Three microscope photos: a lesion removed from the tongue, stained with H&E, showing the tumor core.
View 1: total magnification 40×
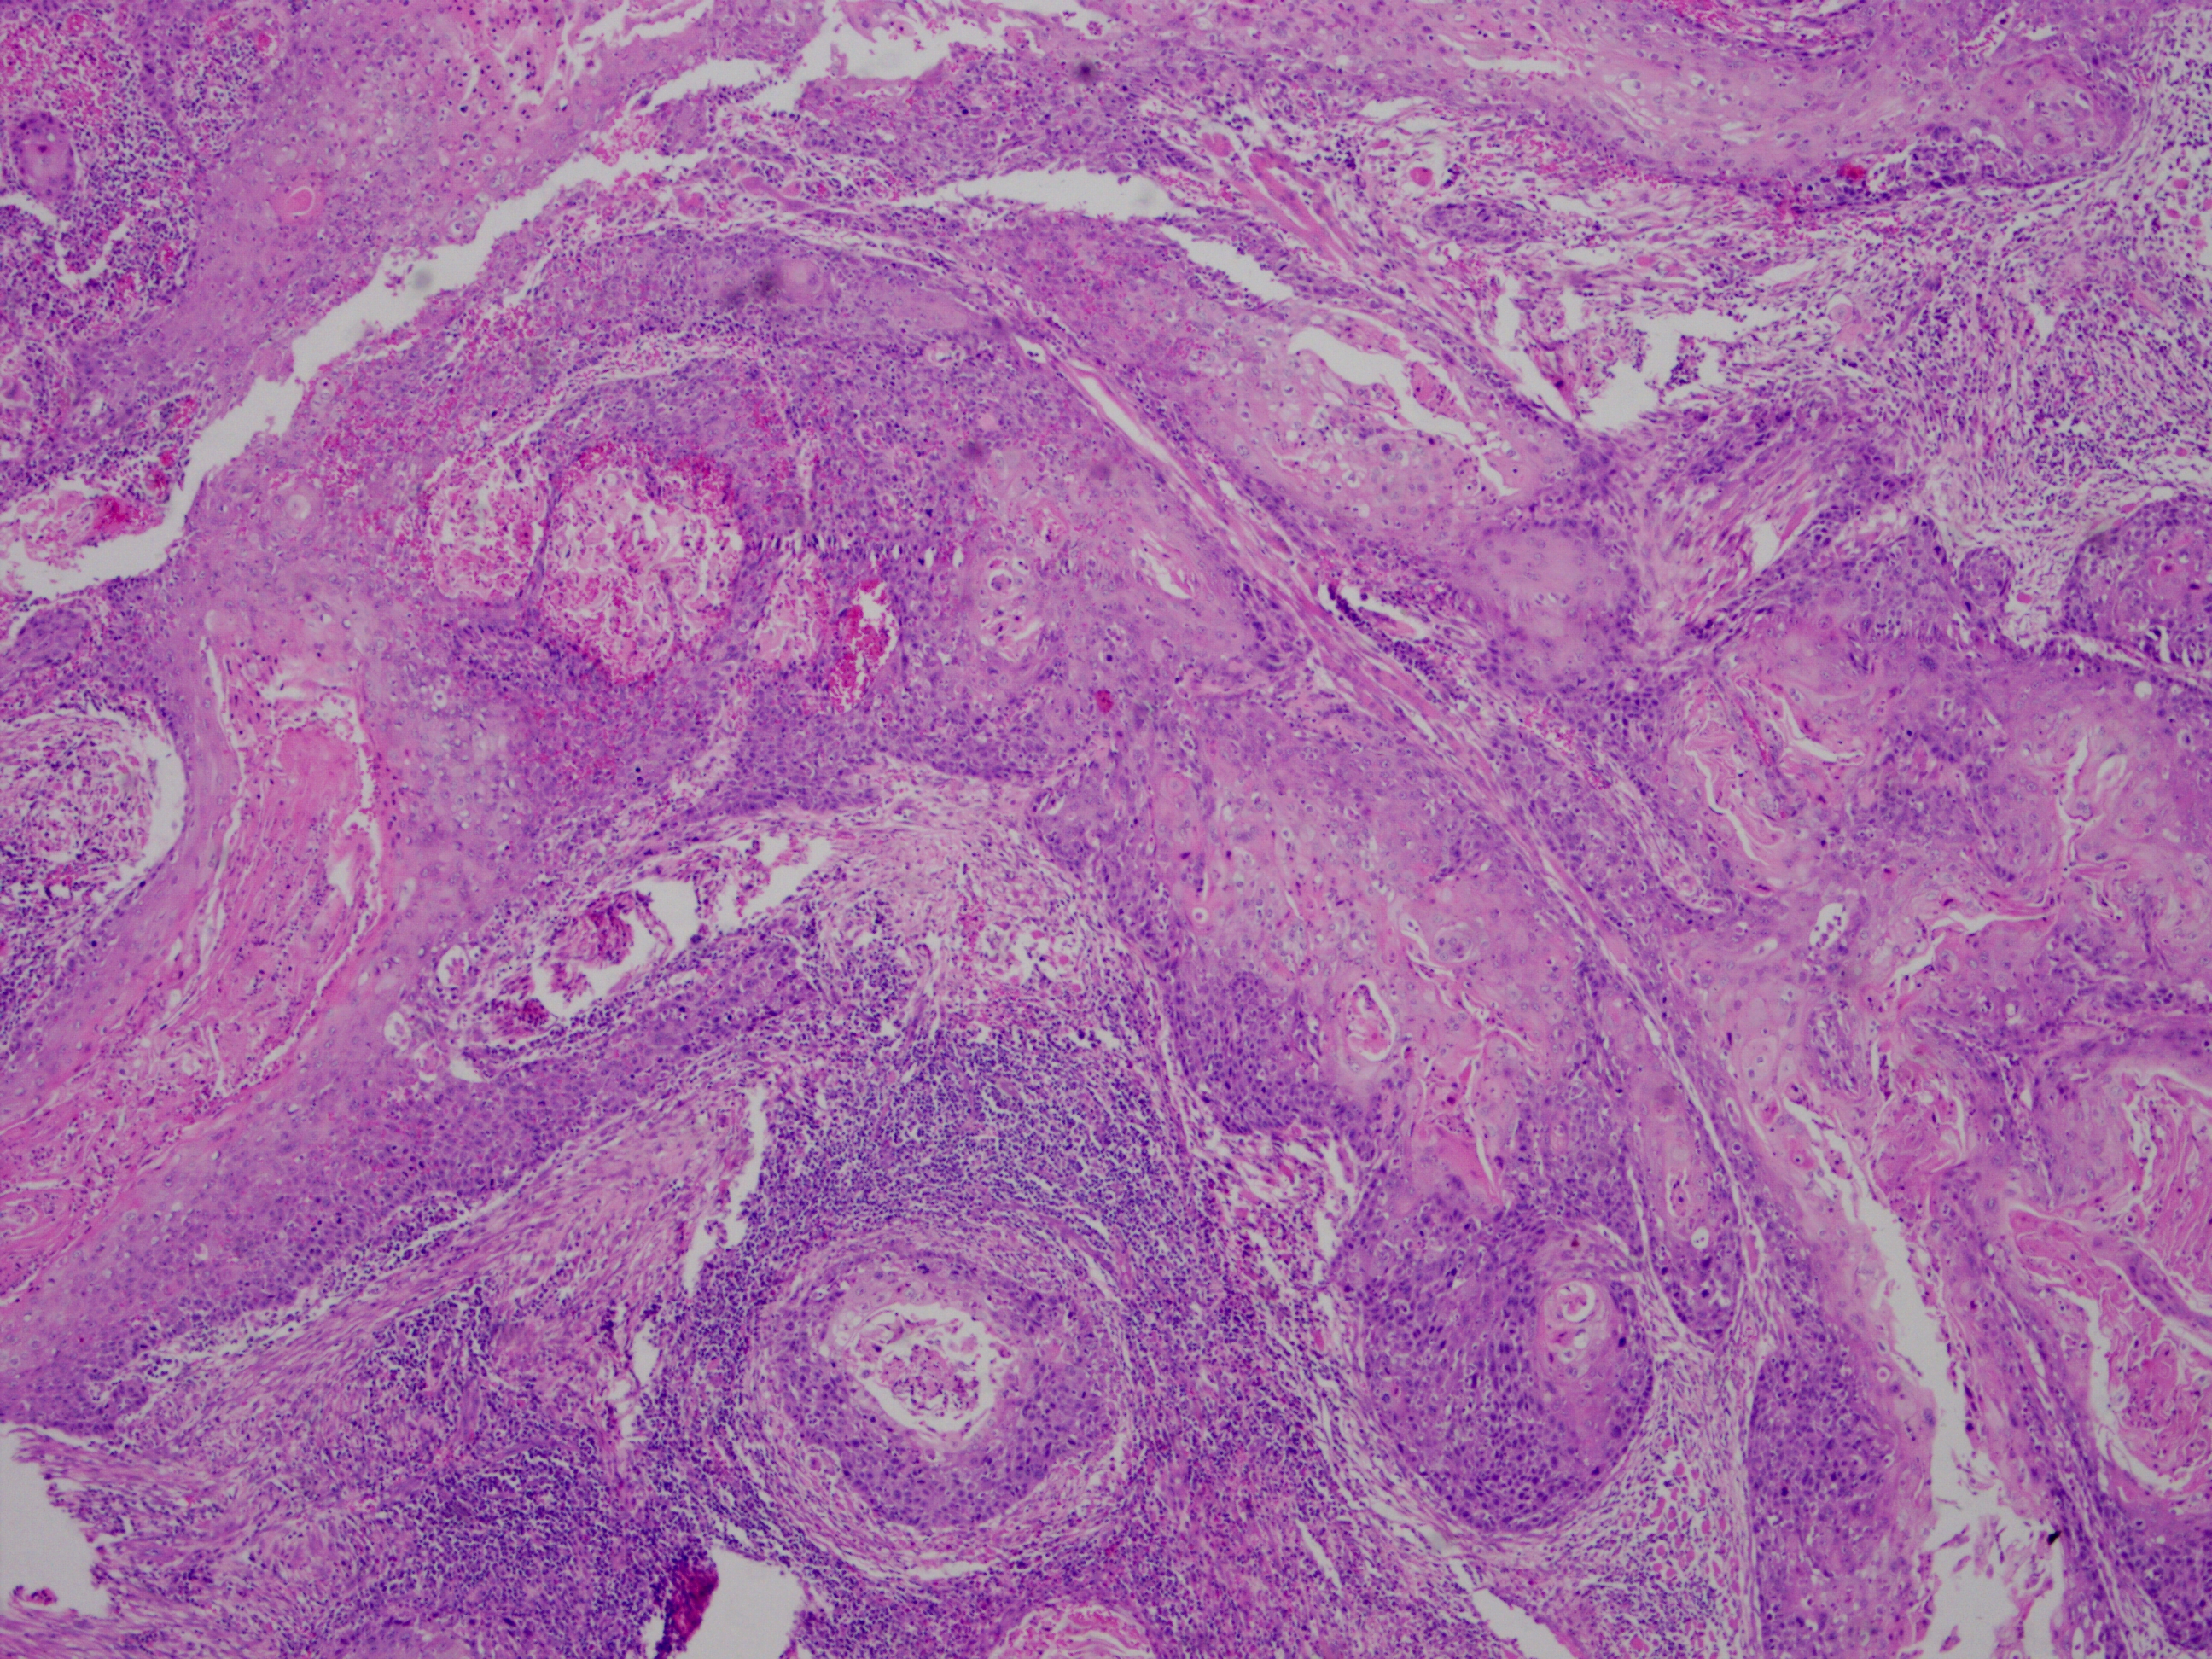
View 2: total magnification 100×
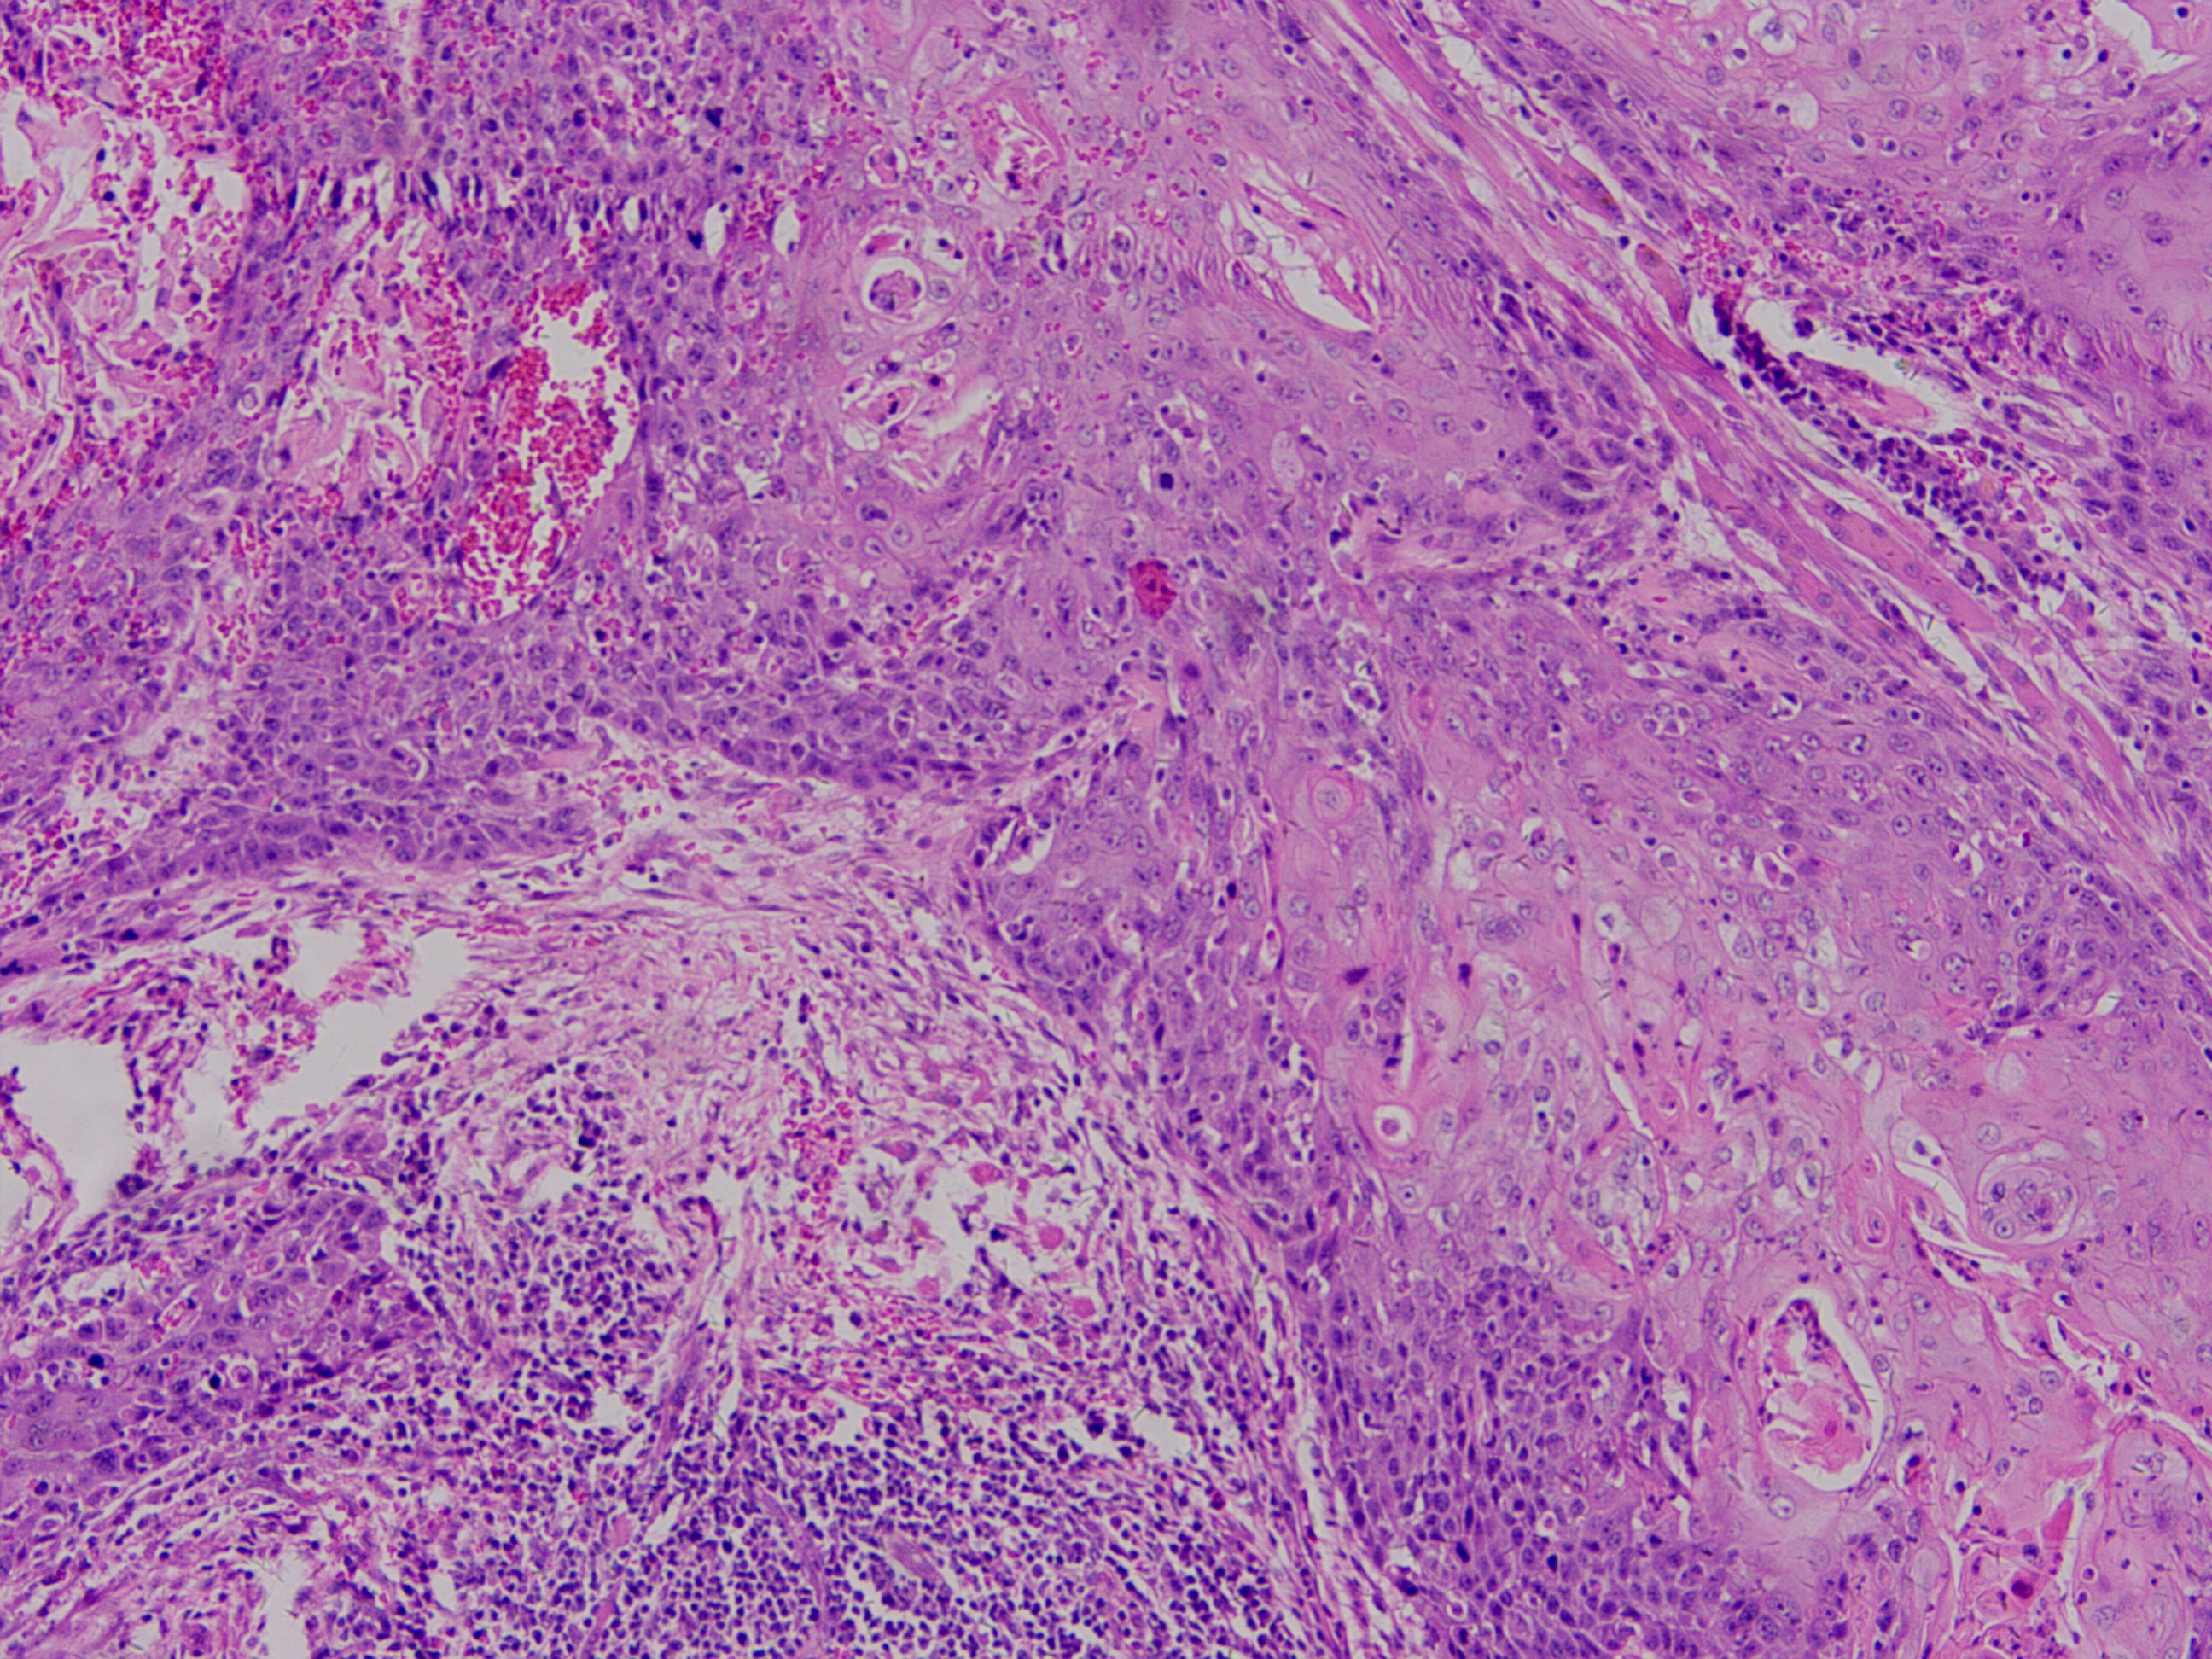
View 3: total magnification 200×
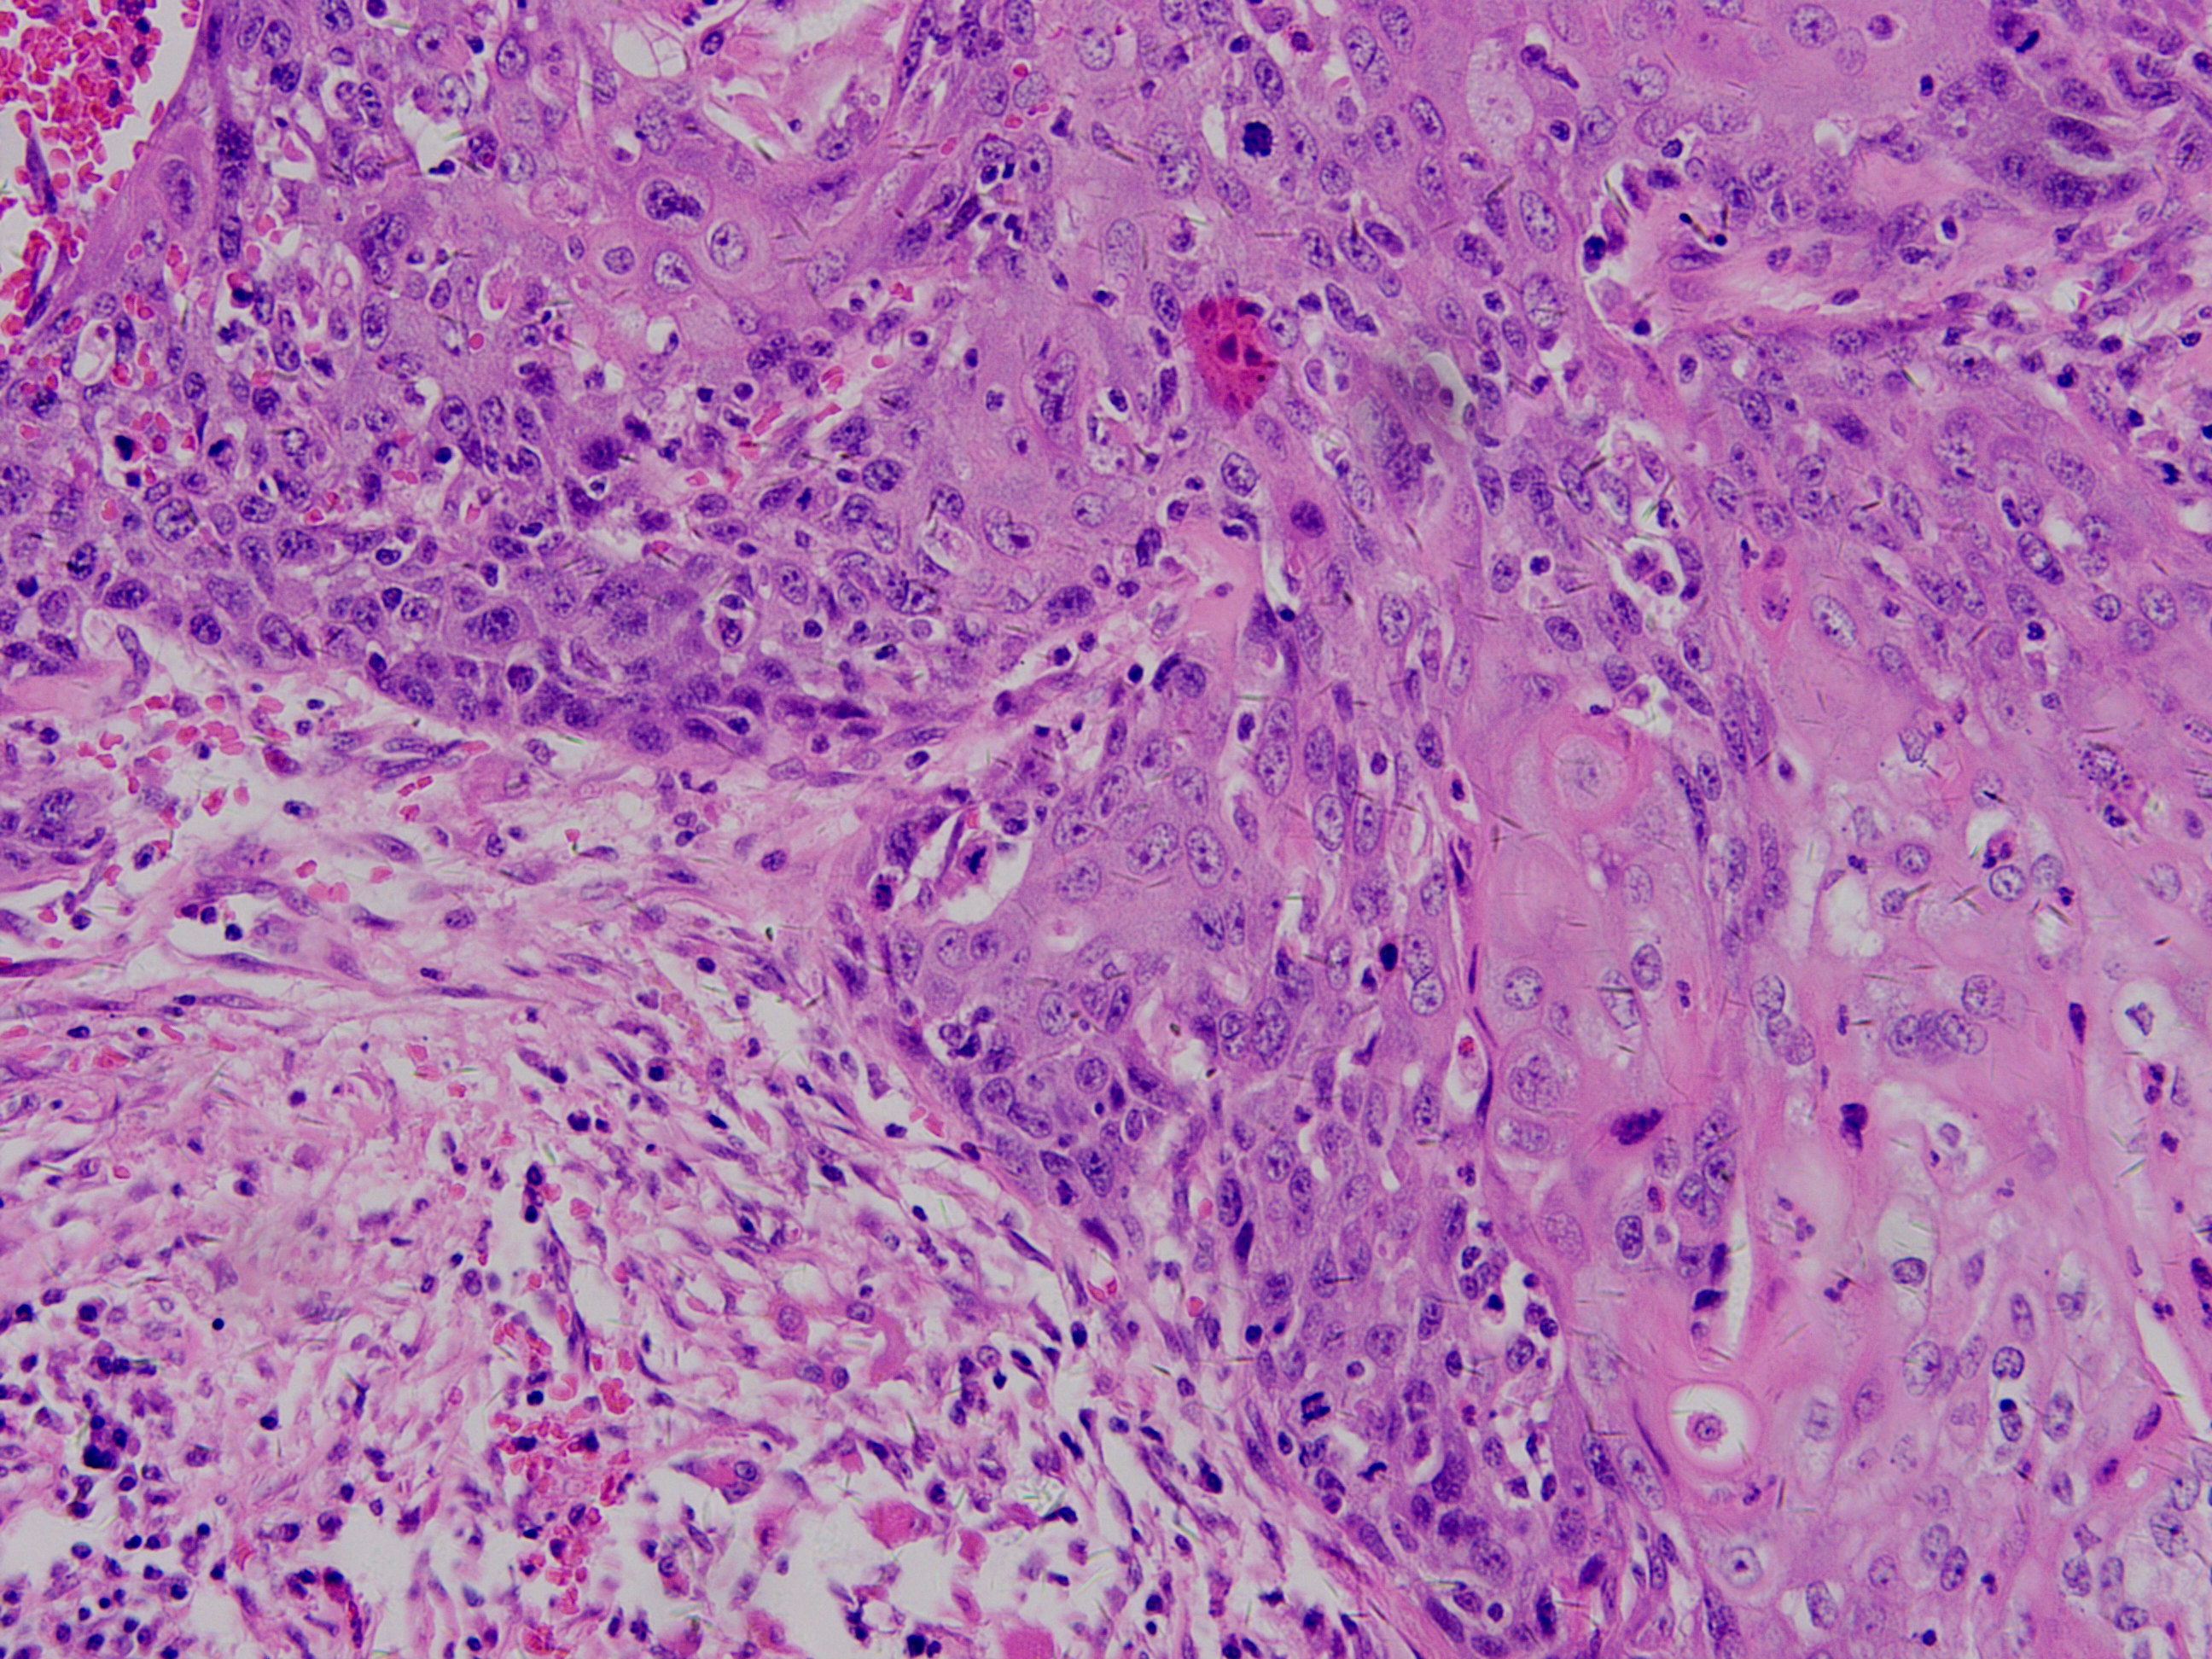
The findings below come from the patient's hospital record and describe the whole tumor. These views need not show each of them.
Pathology gave a diagnosis of squamous cell carcinoma (SCC), well differentiated. The patient's record lists perineural invasion. No evidence of intravascular tumor emboli or lymph node metastasis is recorded. The resection margin was clear of tumor.